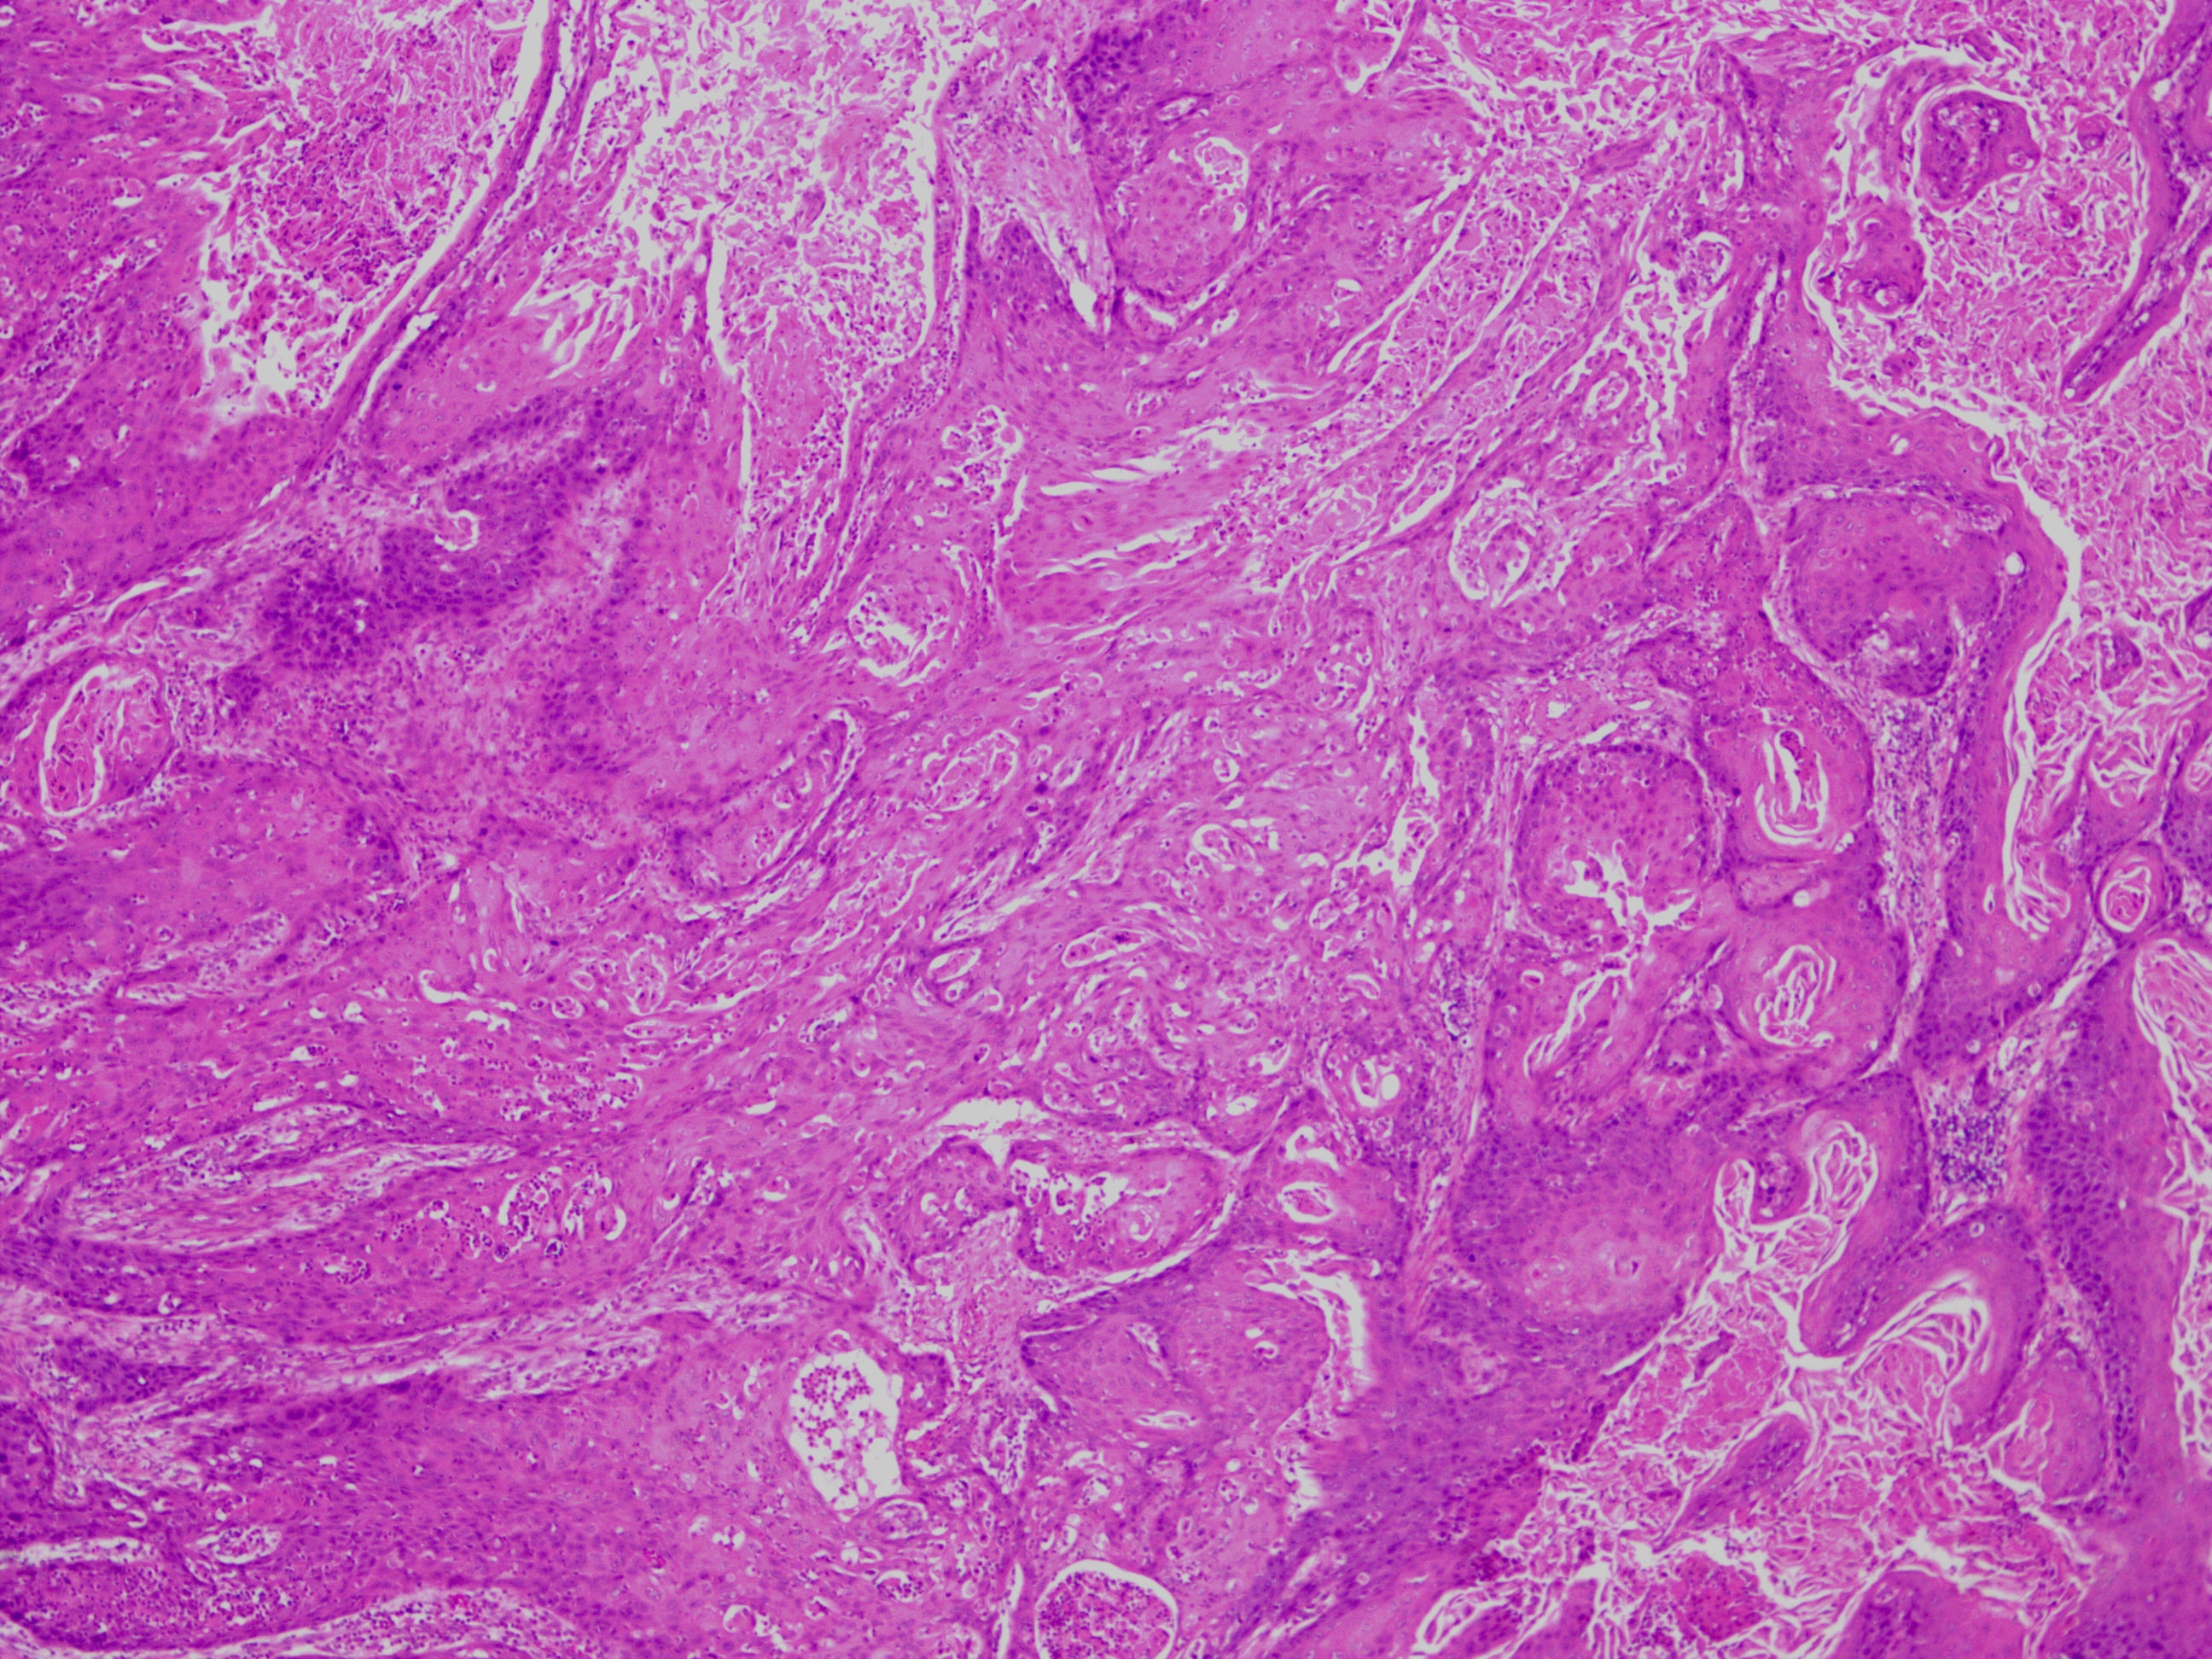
Figure 1. H&E, total magnification 40×.
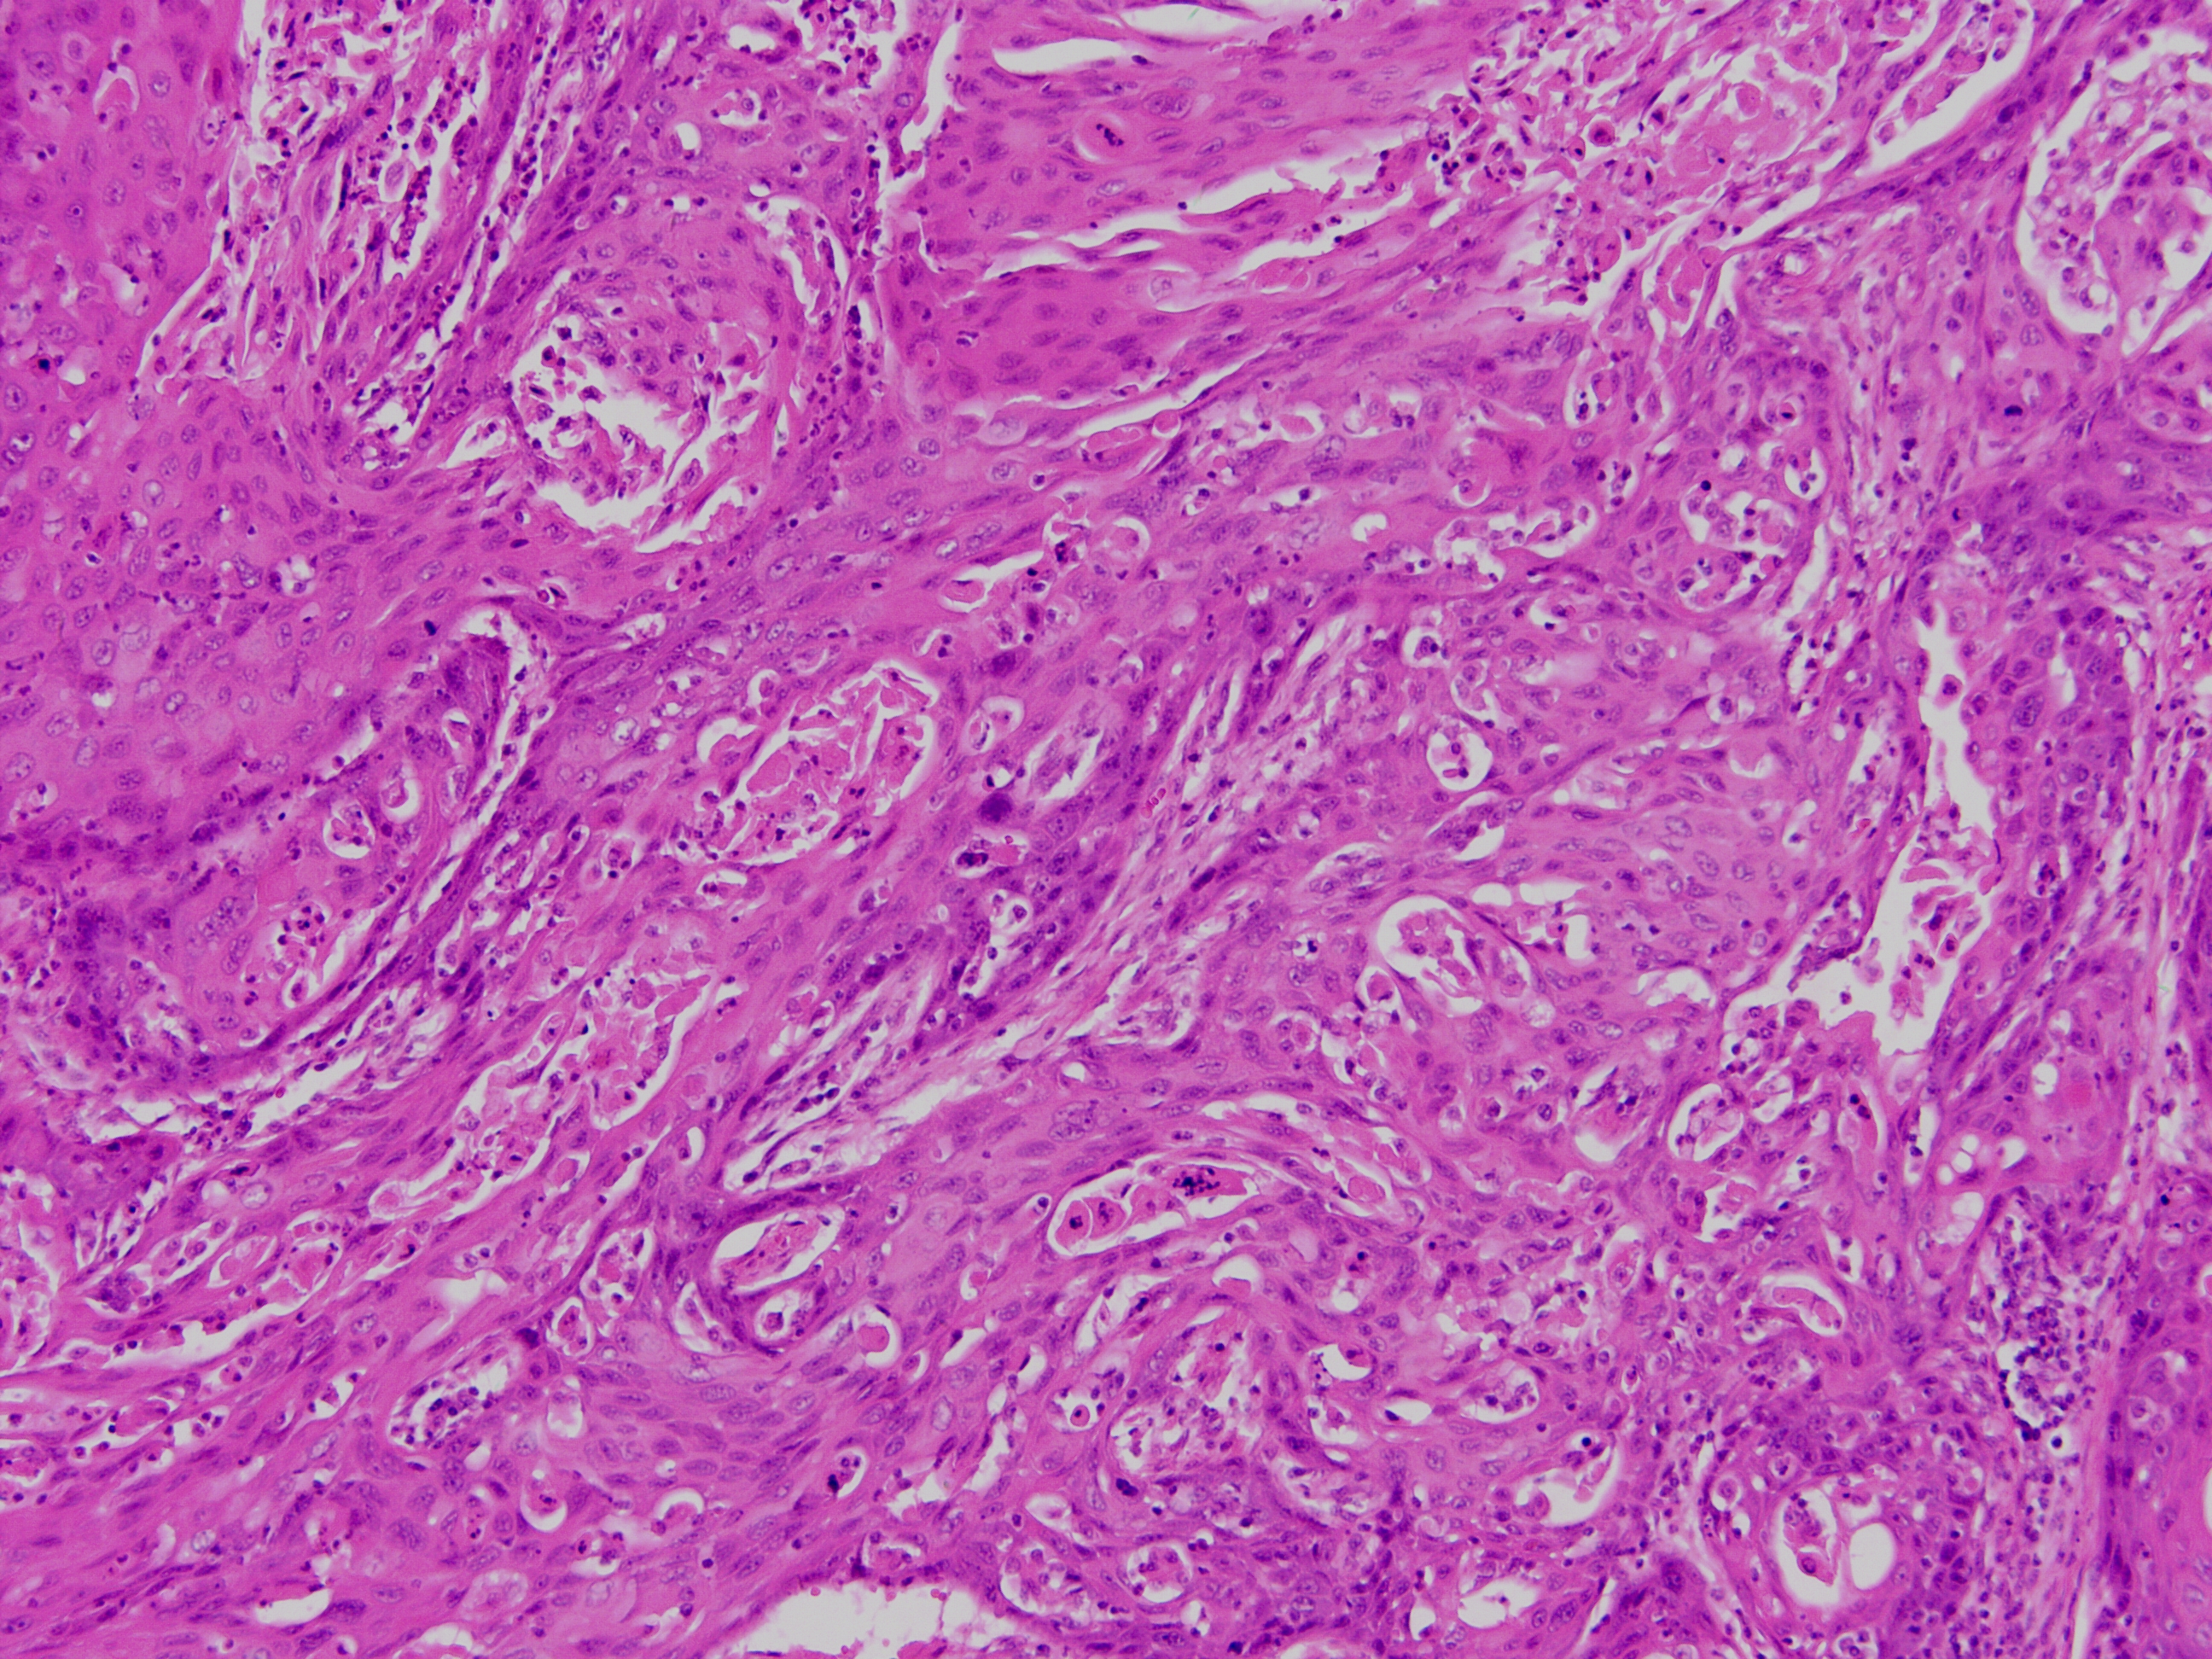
Figure 2. H&E, total magnification 100×.
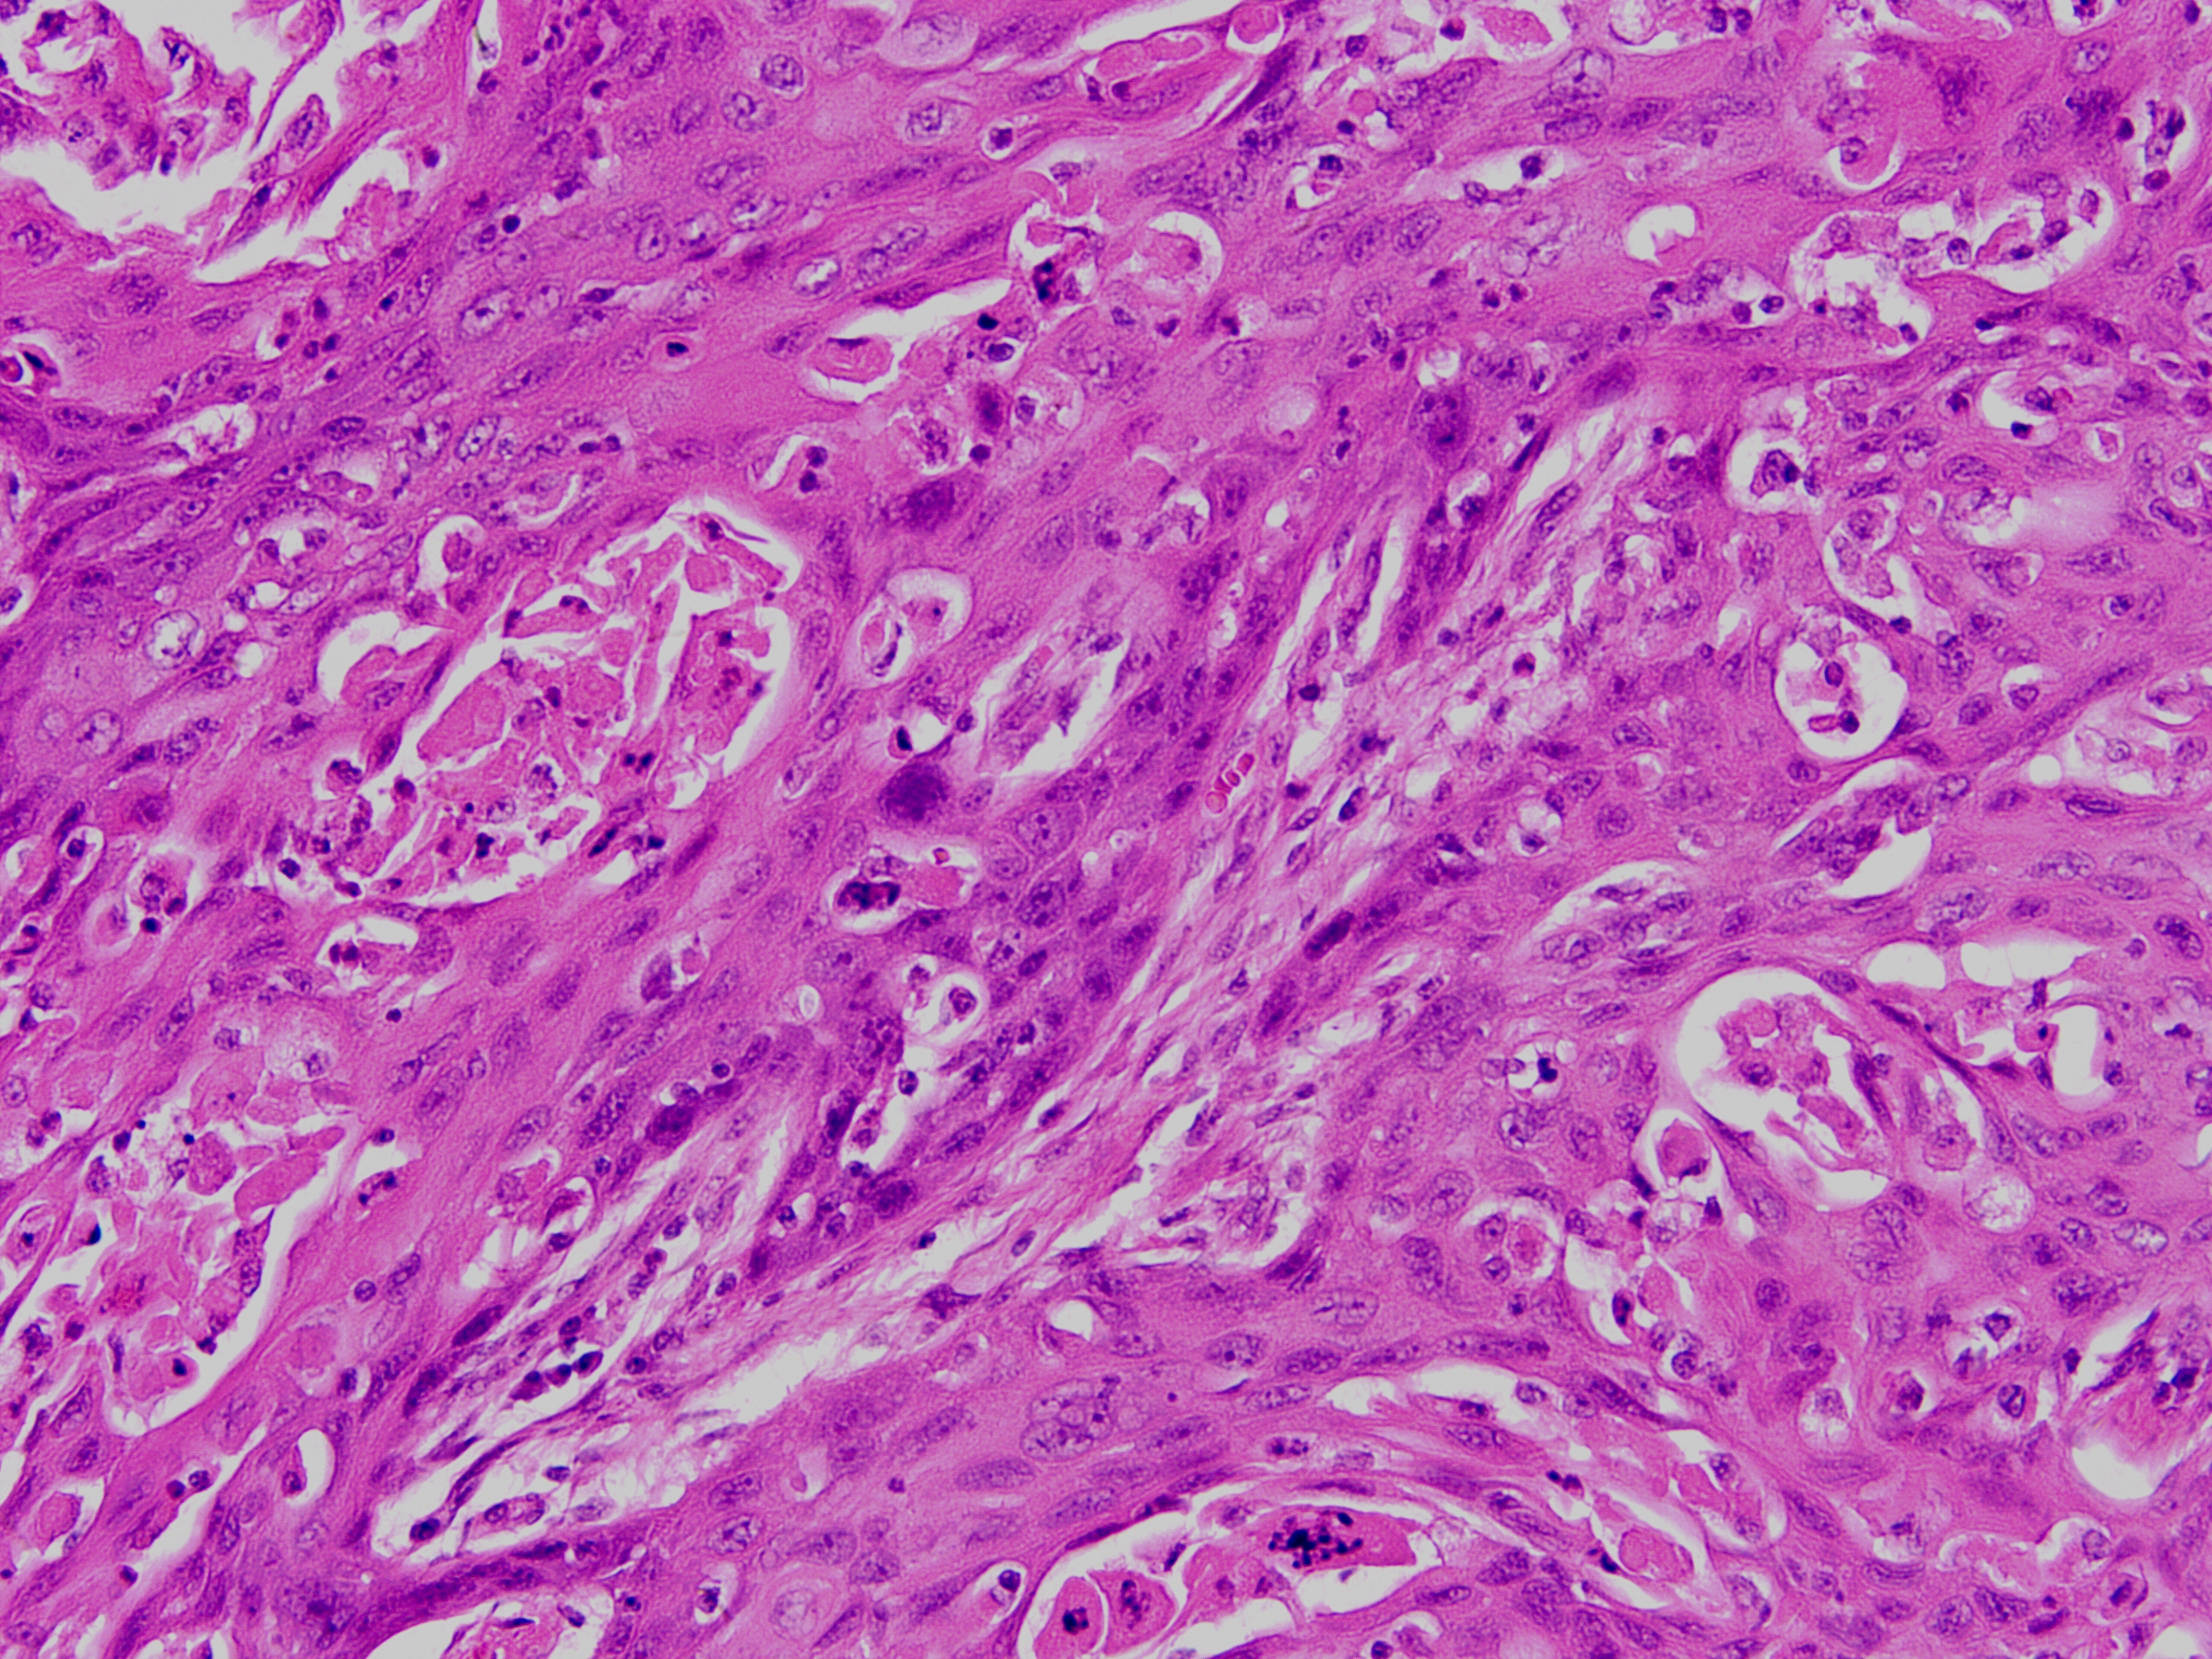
Figure 3. H&E, total magnification 200×.
Paraffin section from the tongue, H&E: three views of one area from the core of the tumor.
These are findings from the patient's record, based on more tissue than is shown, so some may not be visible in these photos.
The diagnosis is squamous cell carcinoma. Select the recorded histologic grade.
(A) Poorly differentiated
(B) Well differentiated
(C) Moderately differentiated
Answer: (B) Well differentiated.
The record notes metastasis to head and neck lymph nodes. There is no record of vascular invasion or perineural invasion (PNI). The surgical margin was recorded as clear of tumor.